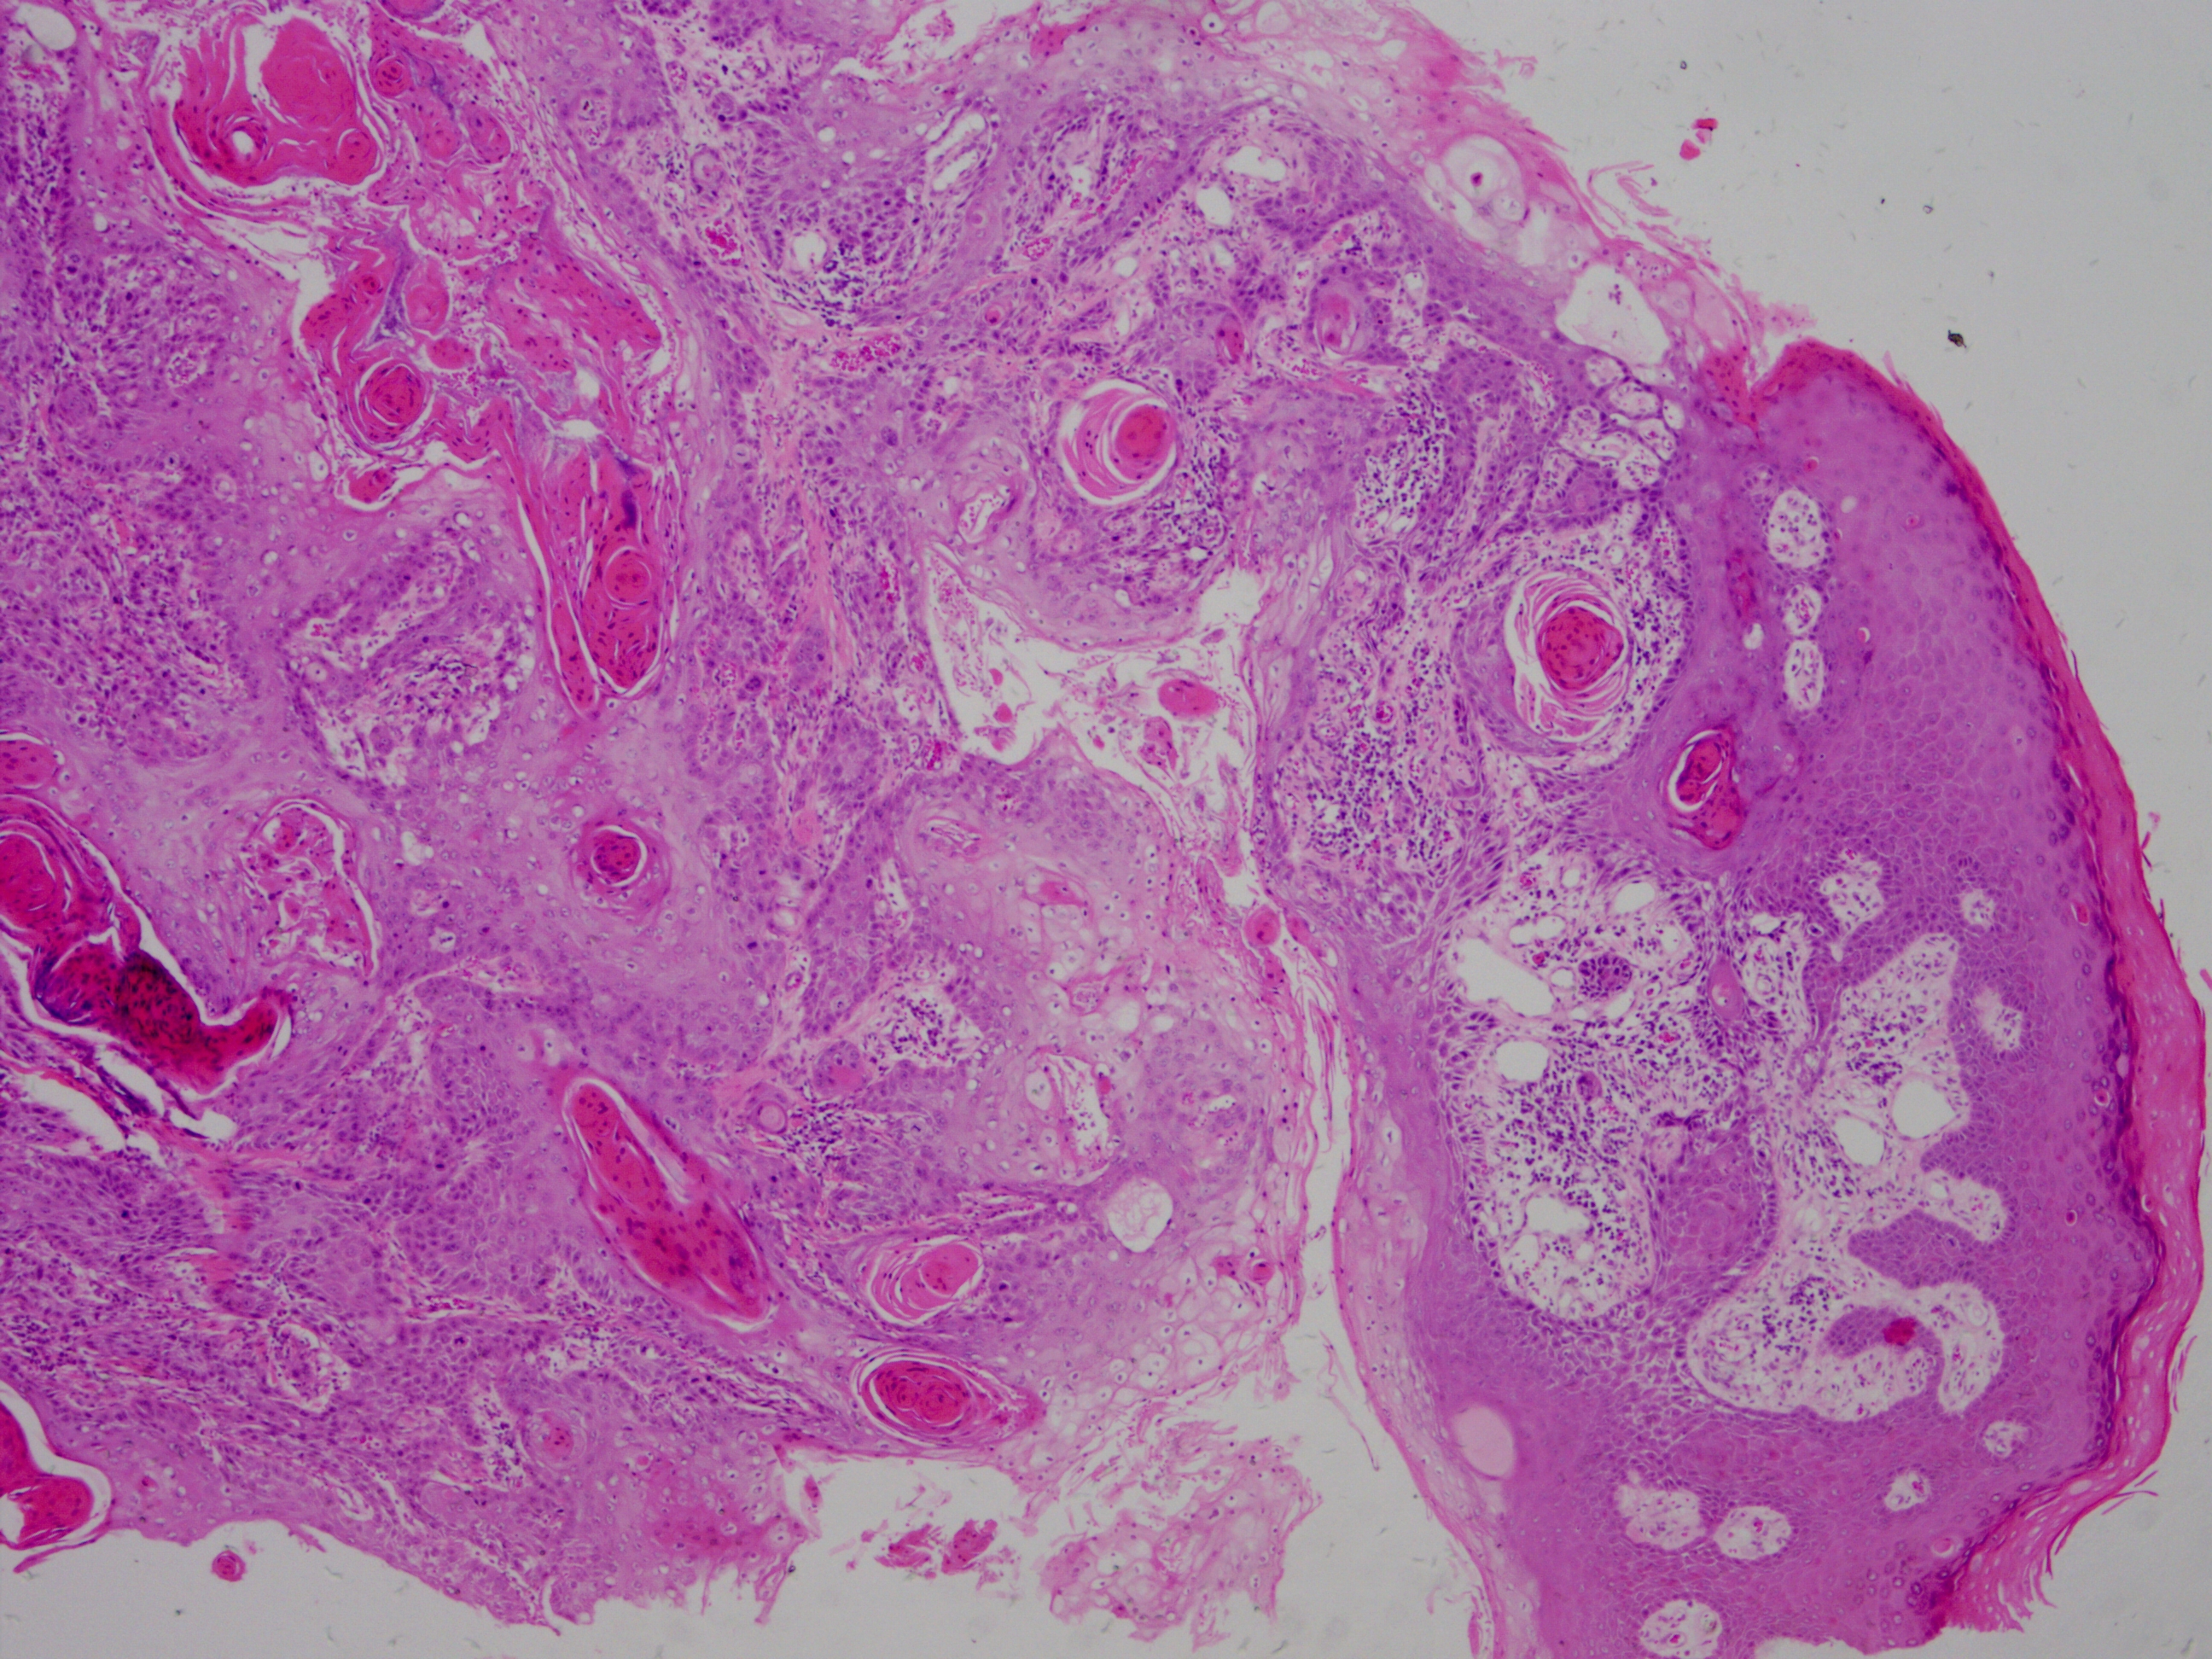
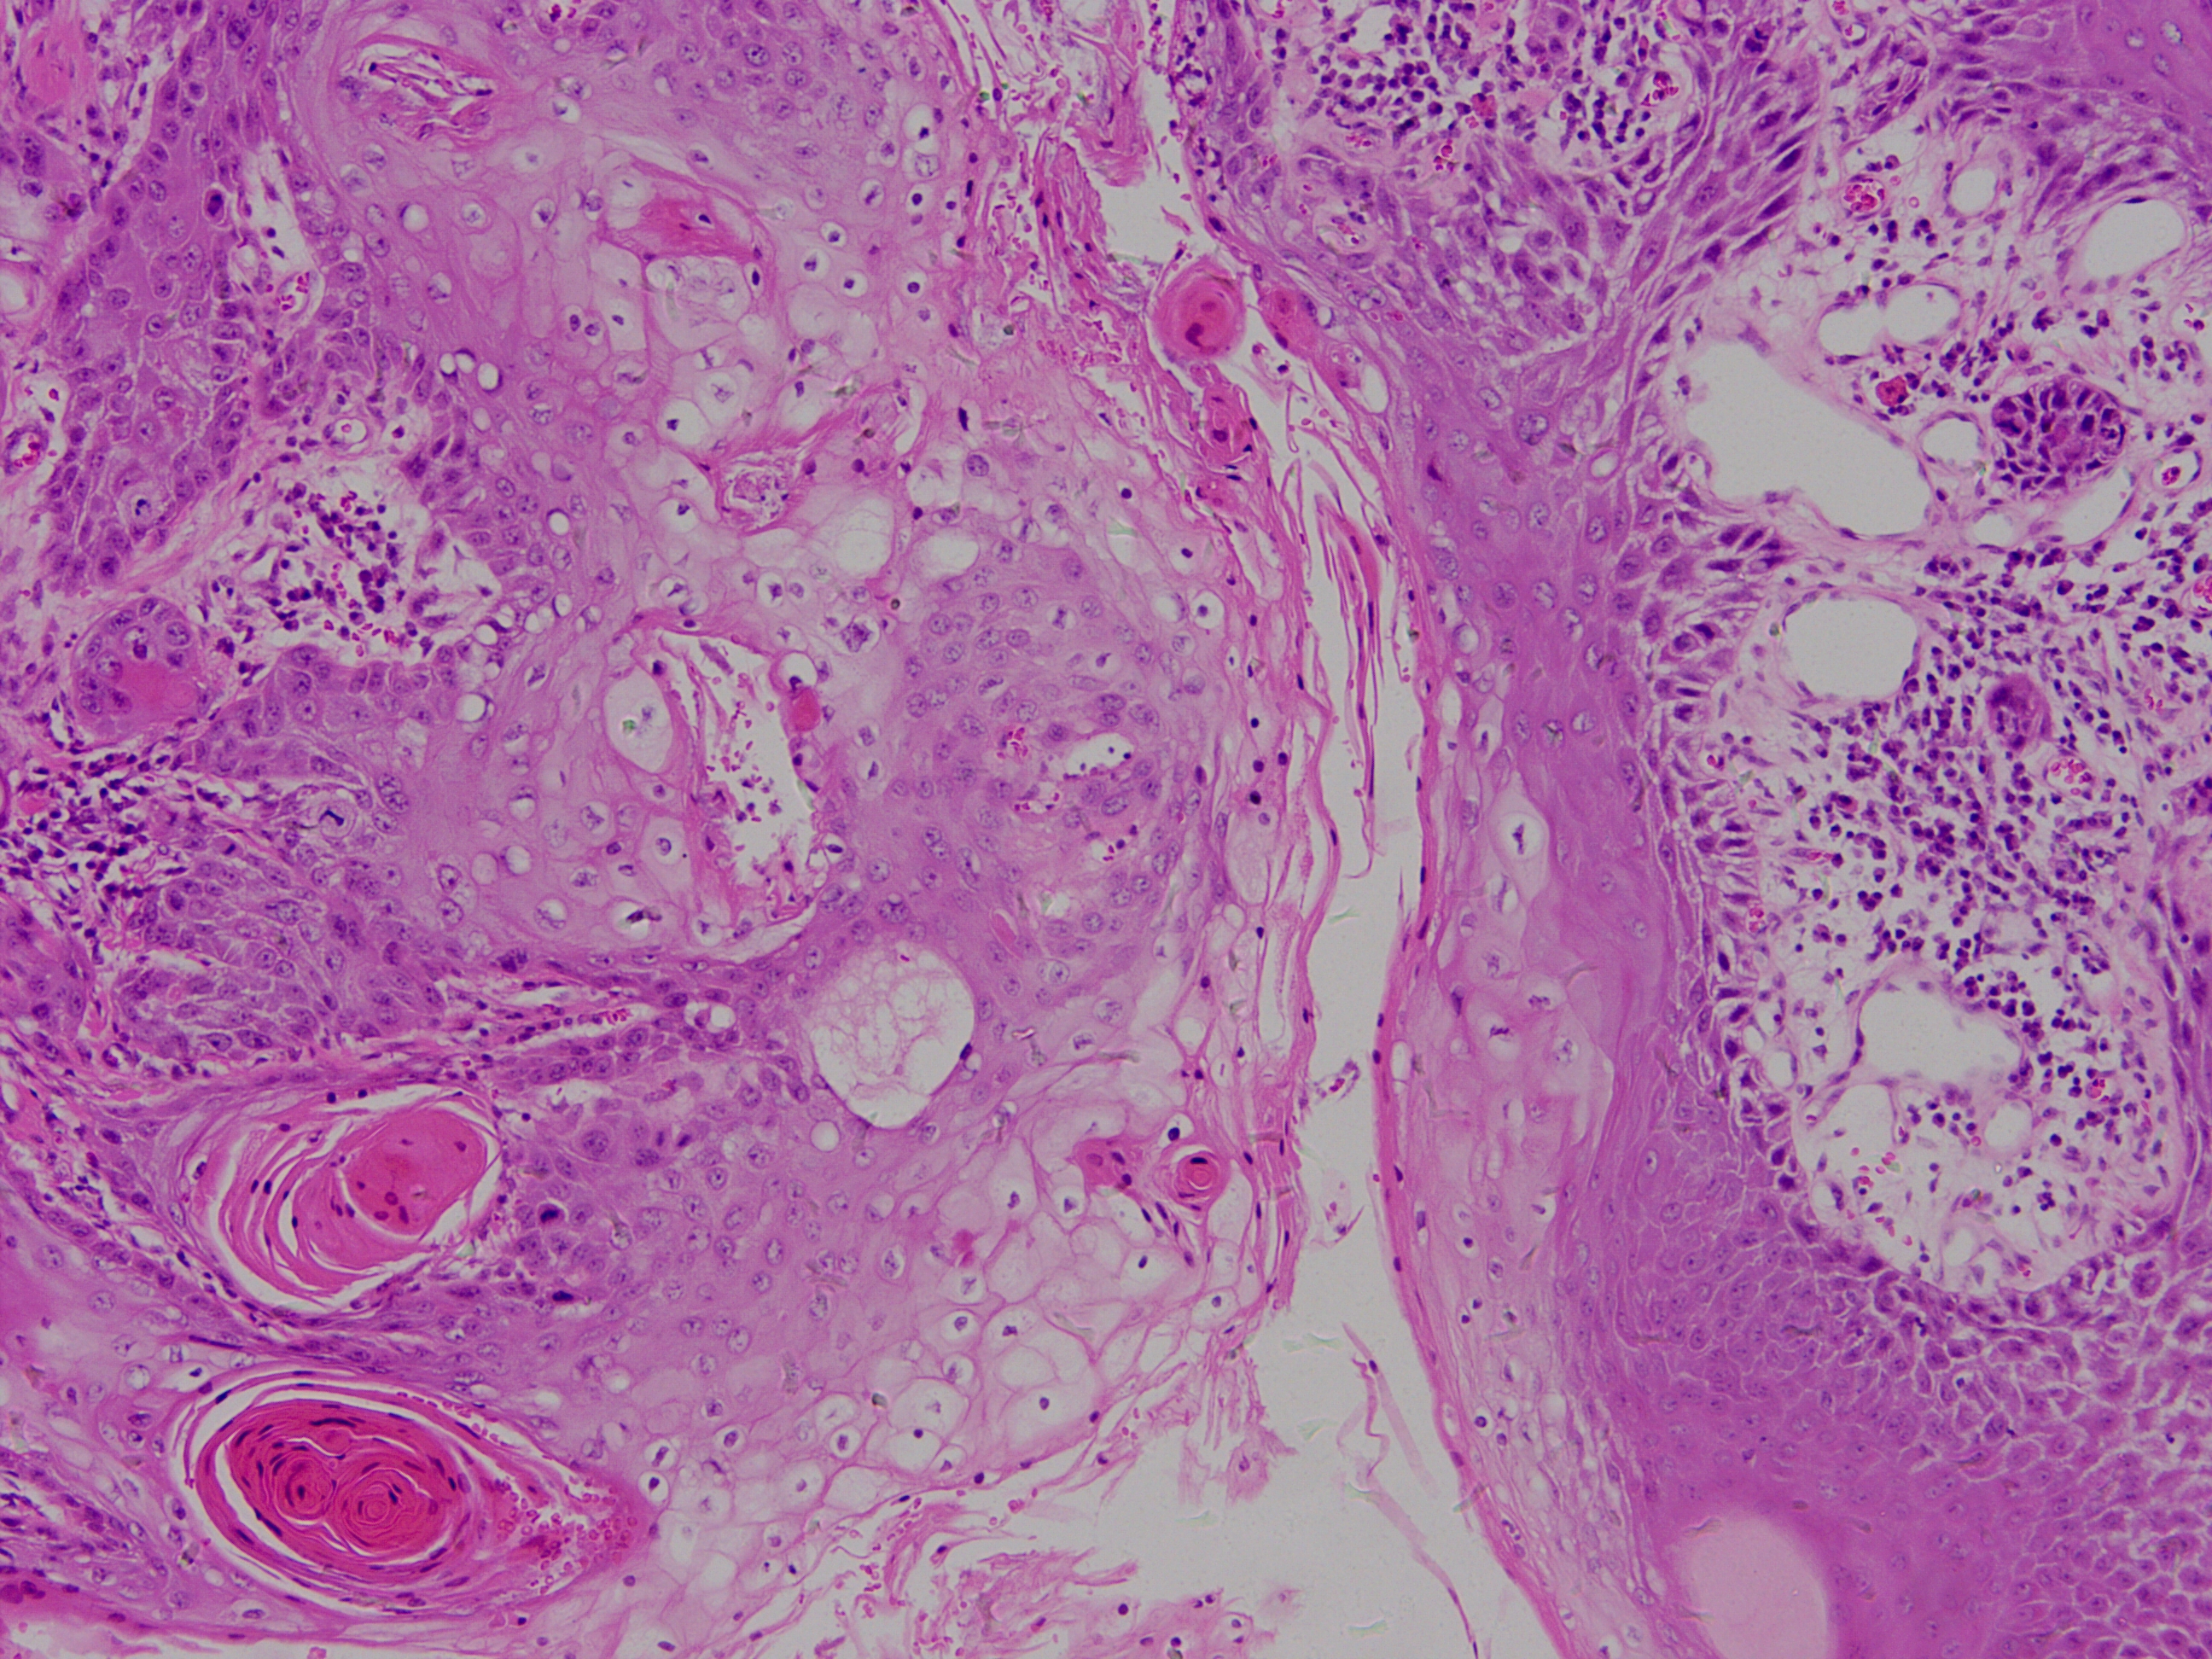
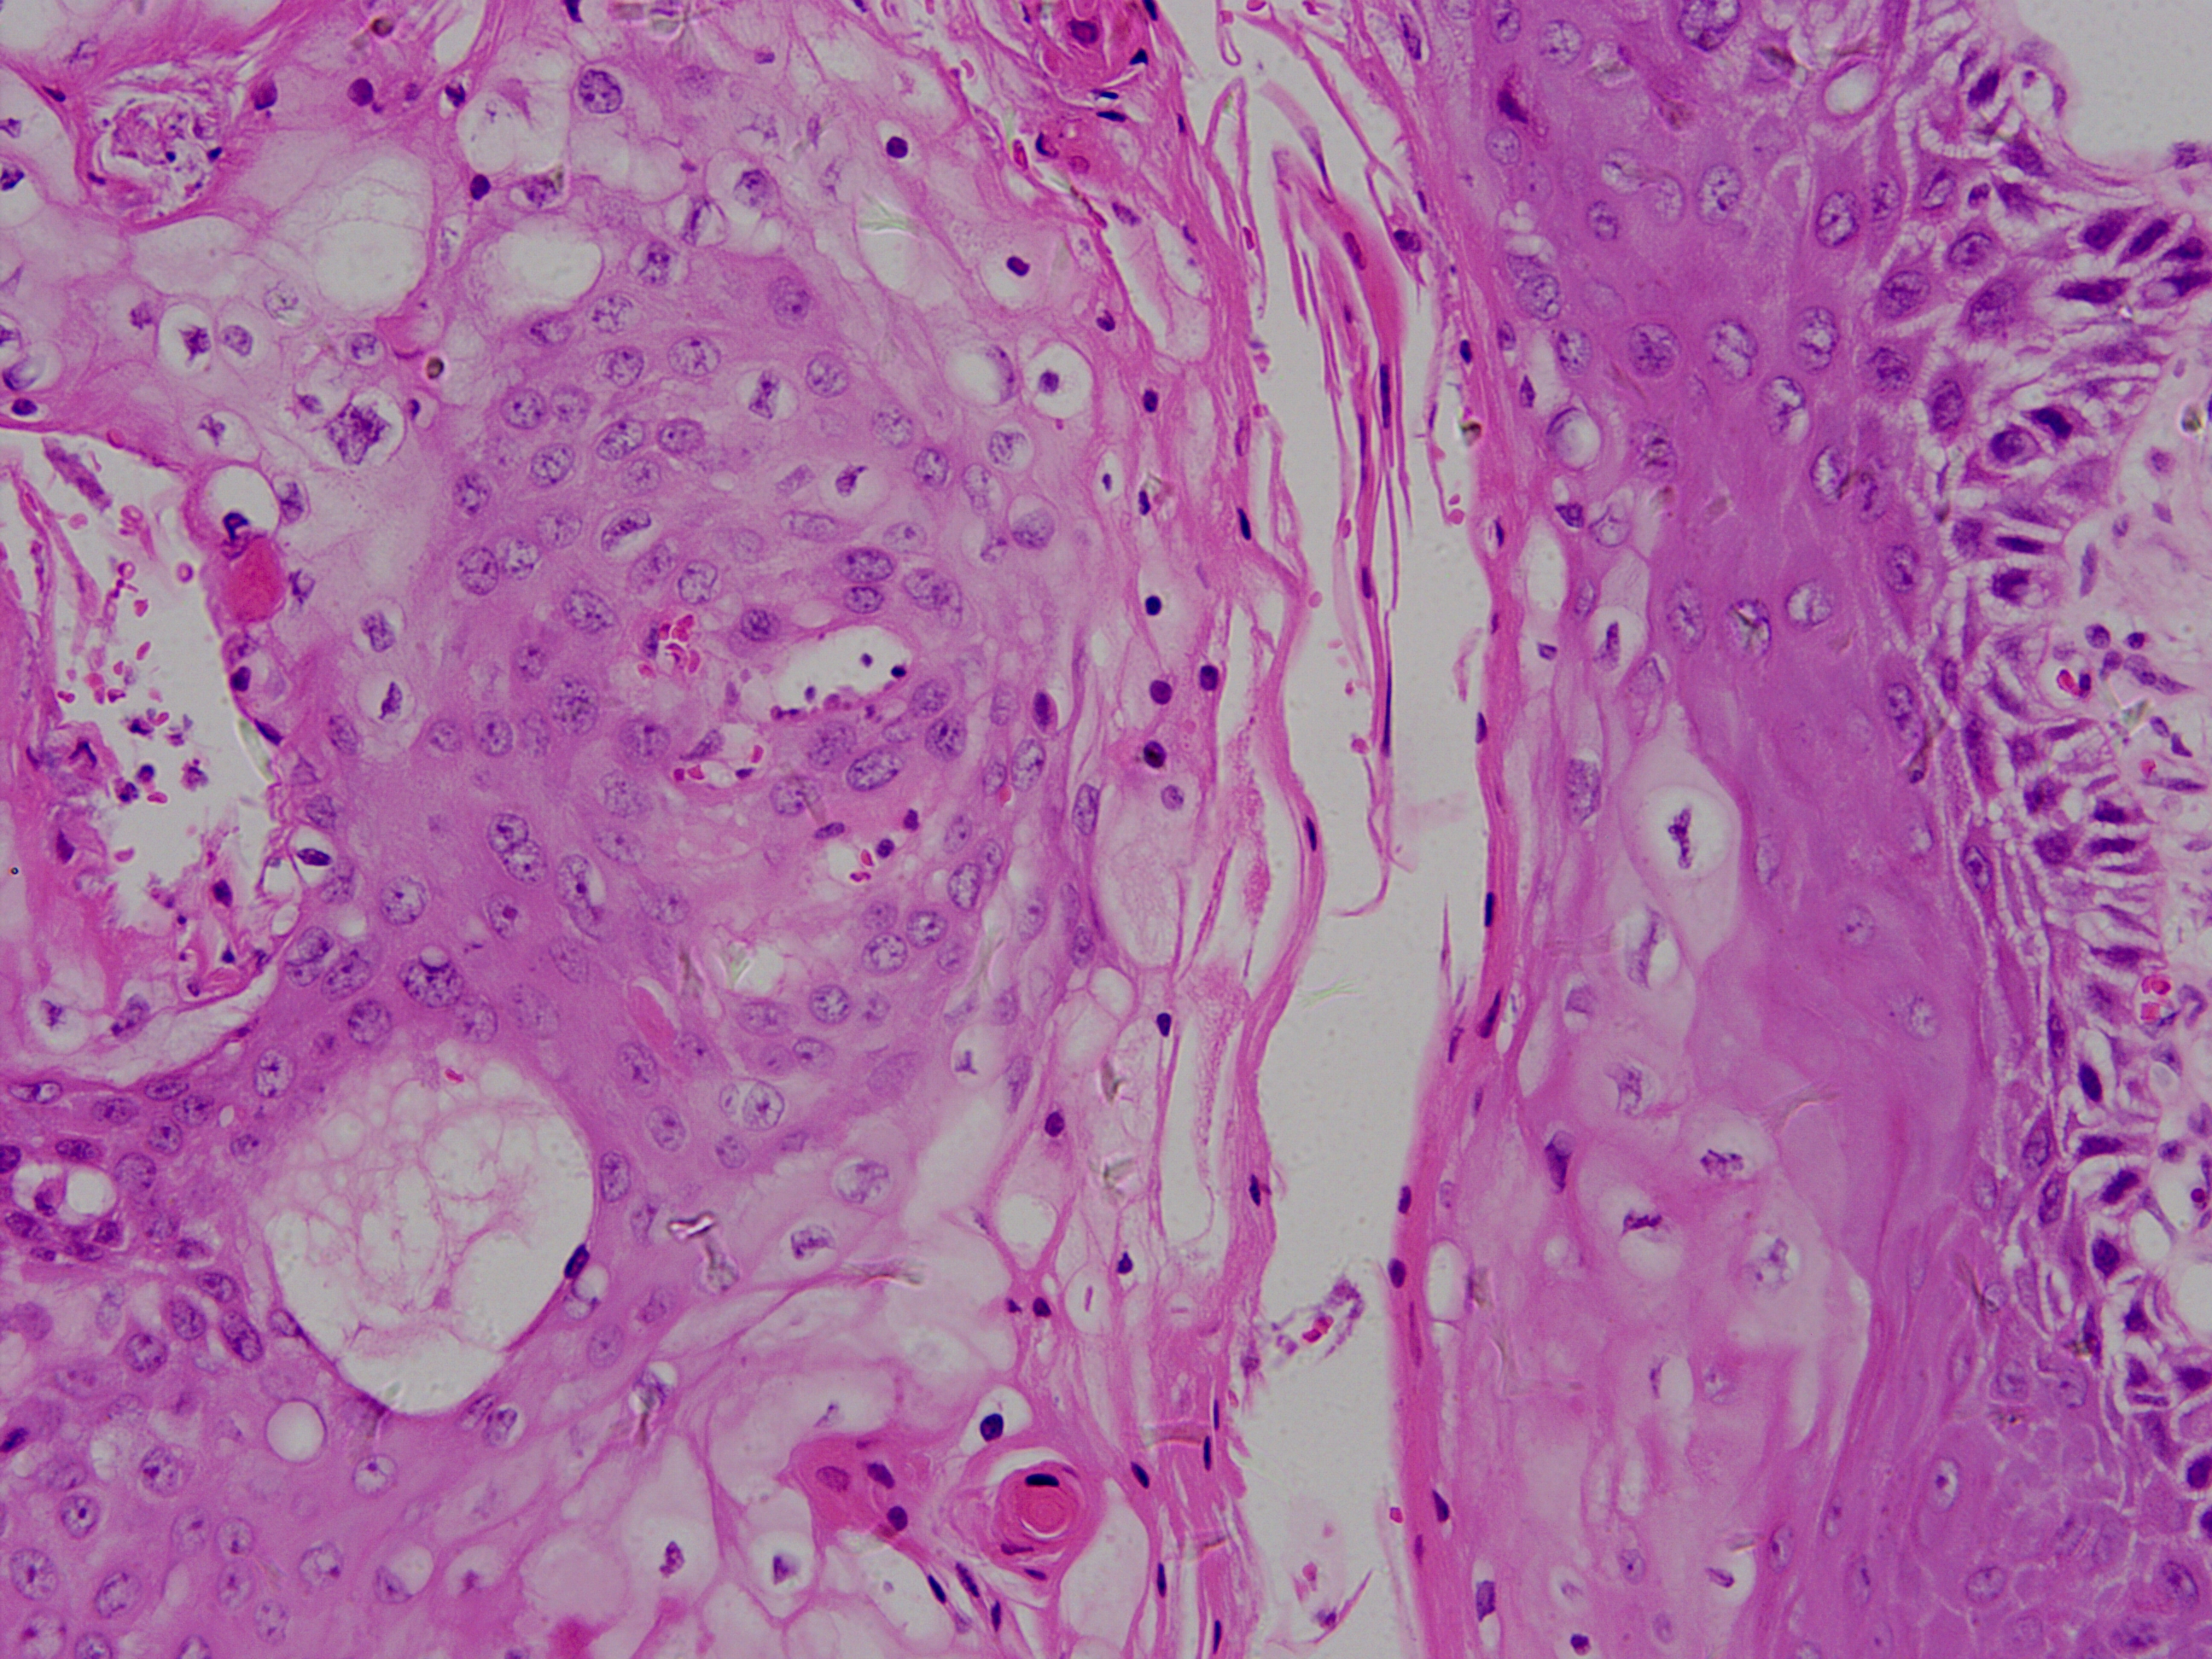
Light microscopy, hematoxylin and eosin stain, tissue from the gingiva or jaw. In view is the lesion at original magnifications of x40, x100 and x200, in that order.
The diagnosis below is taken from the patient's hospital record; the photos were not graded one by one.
{
  "diagnosis": "oral squamous cell carcinoma",
  "differentiation": "well differentiated"
}